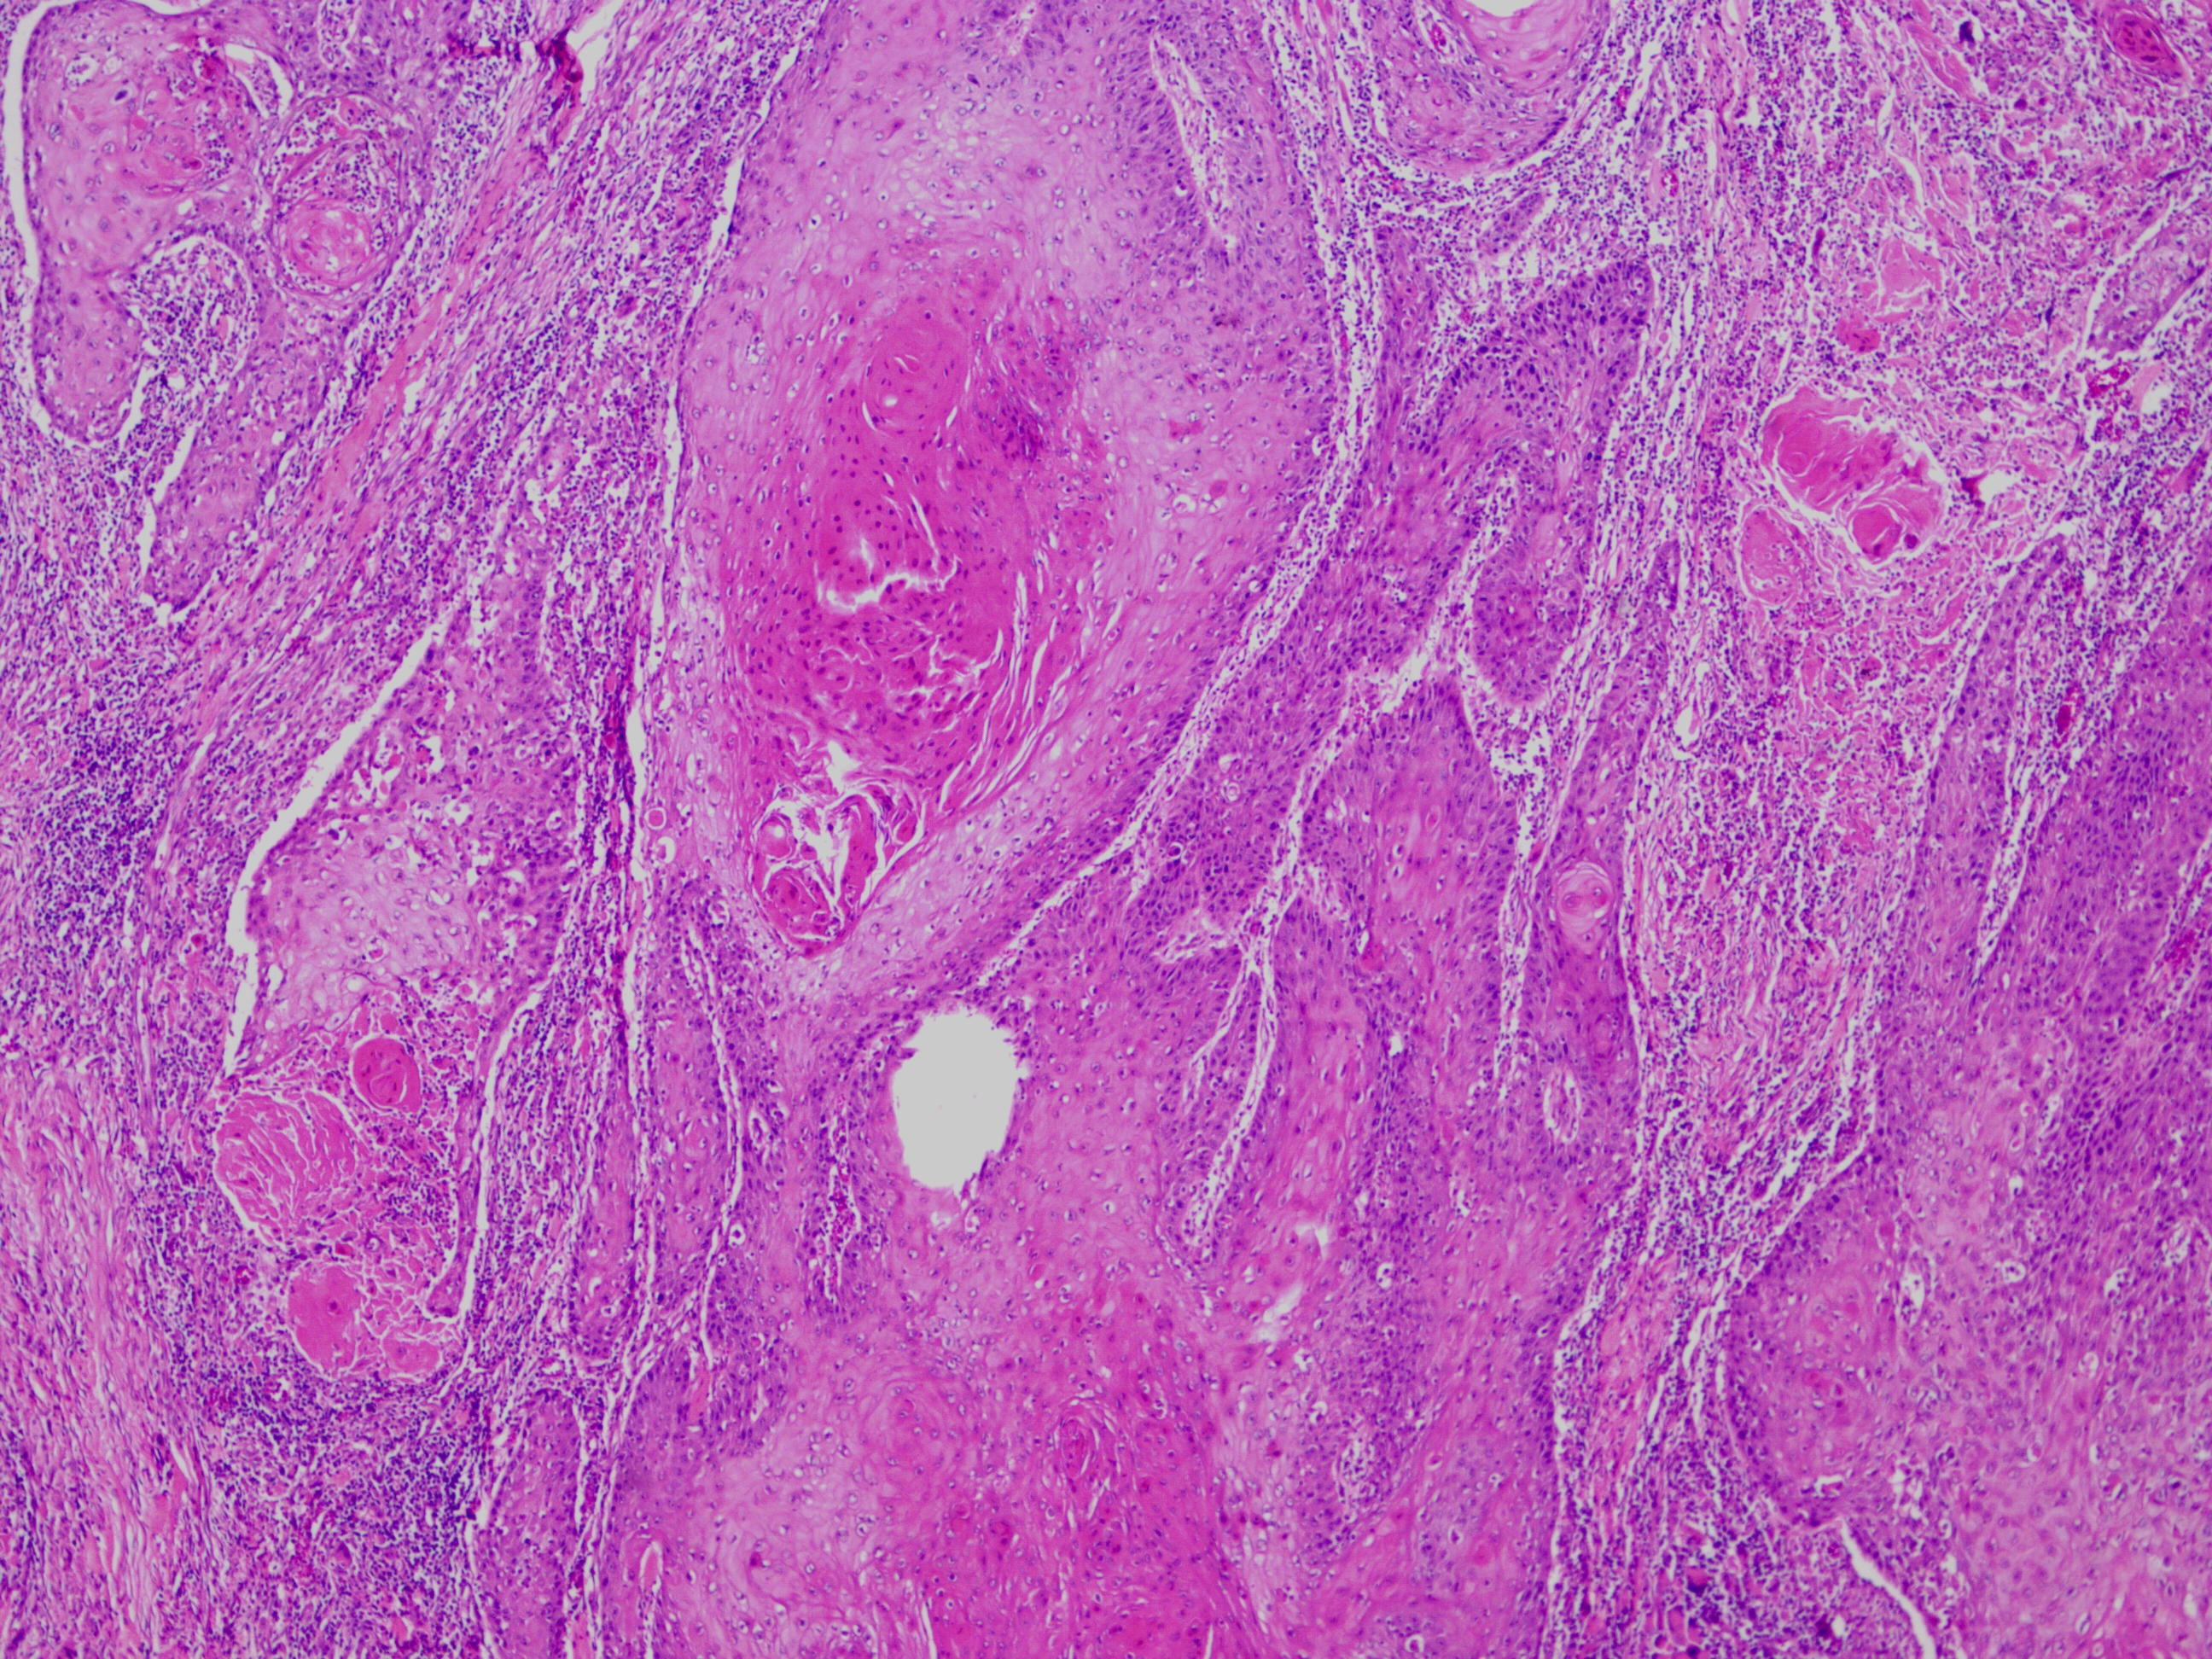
Figure 1. H&E, original magnification ×40.
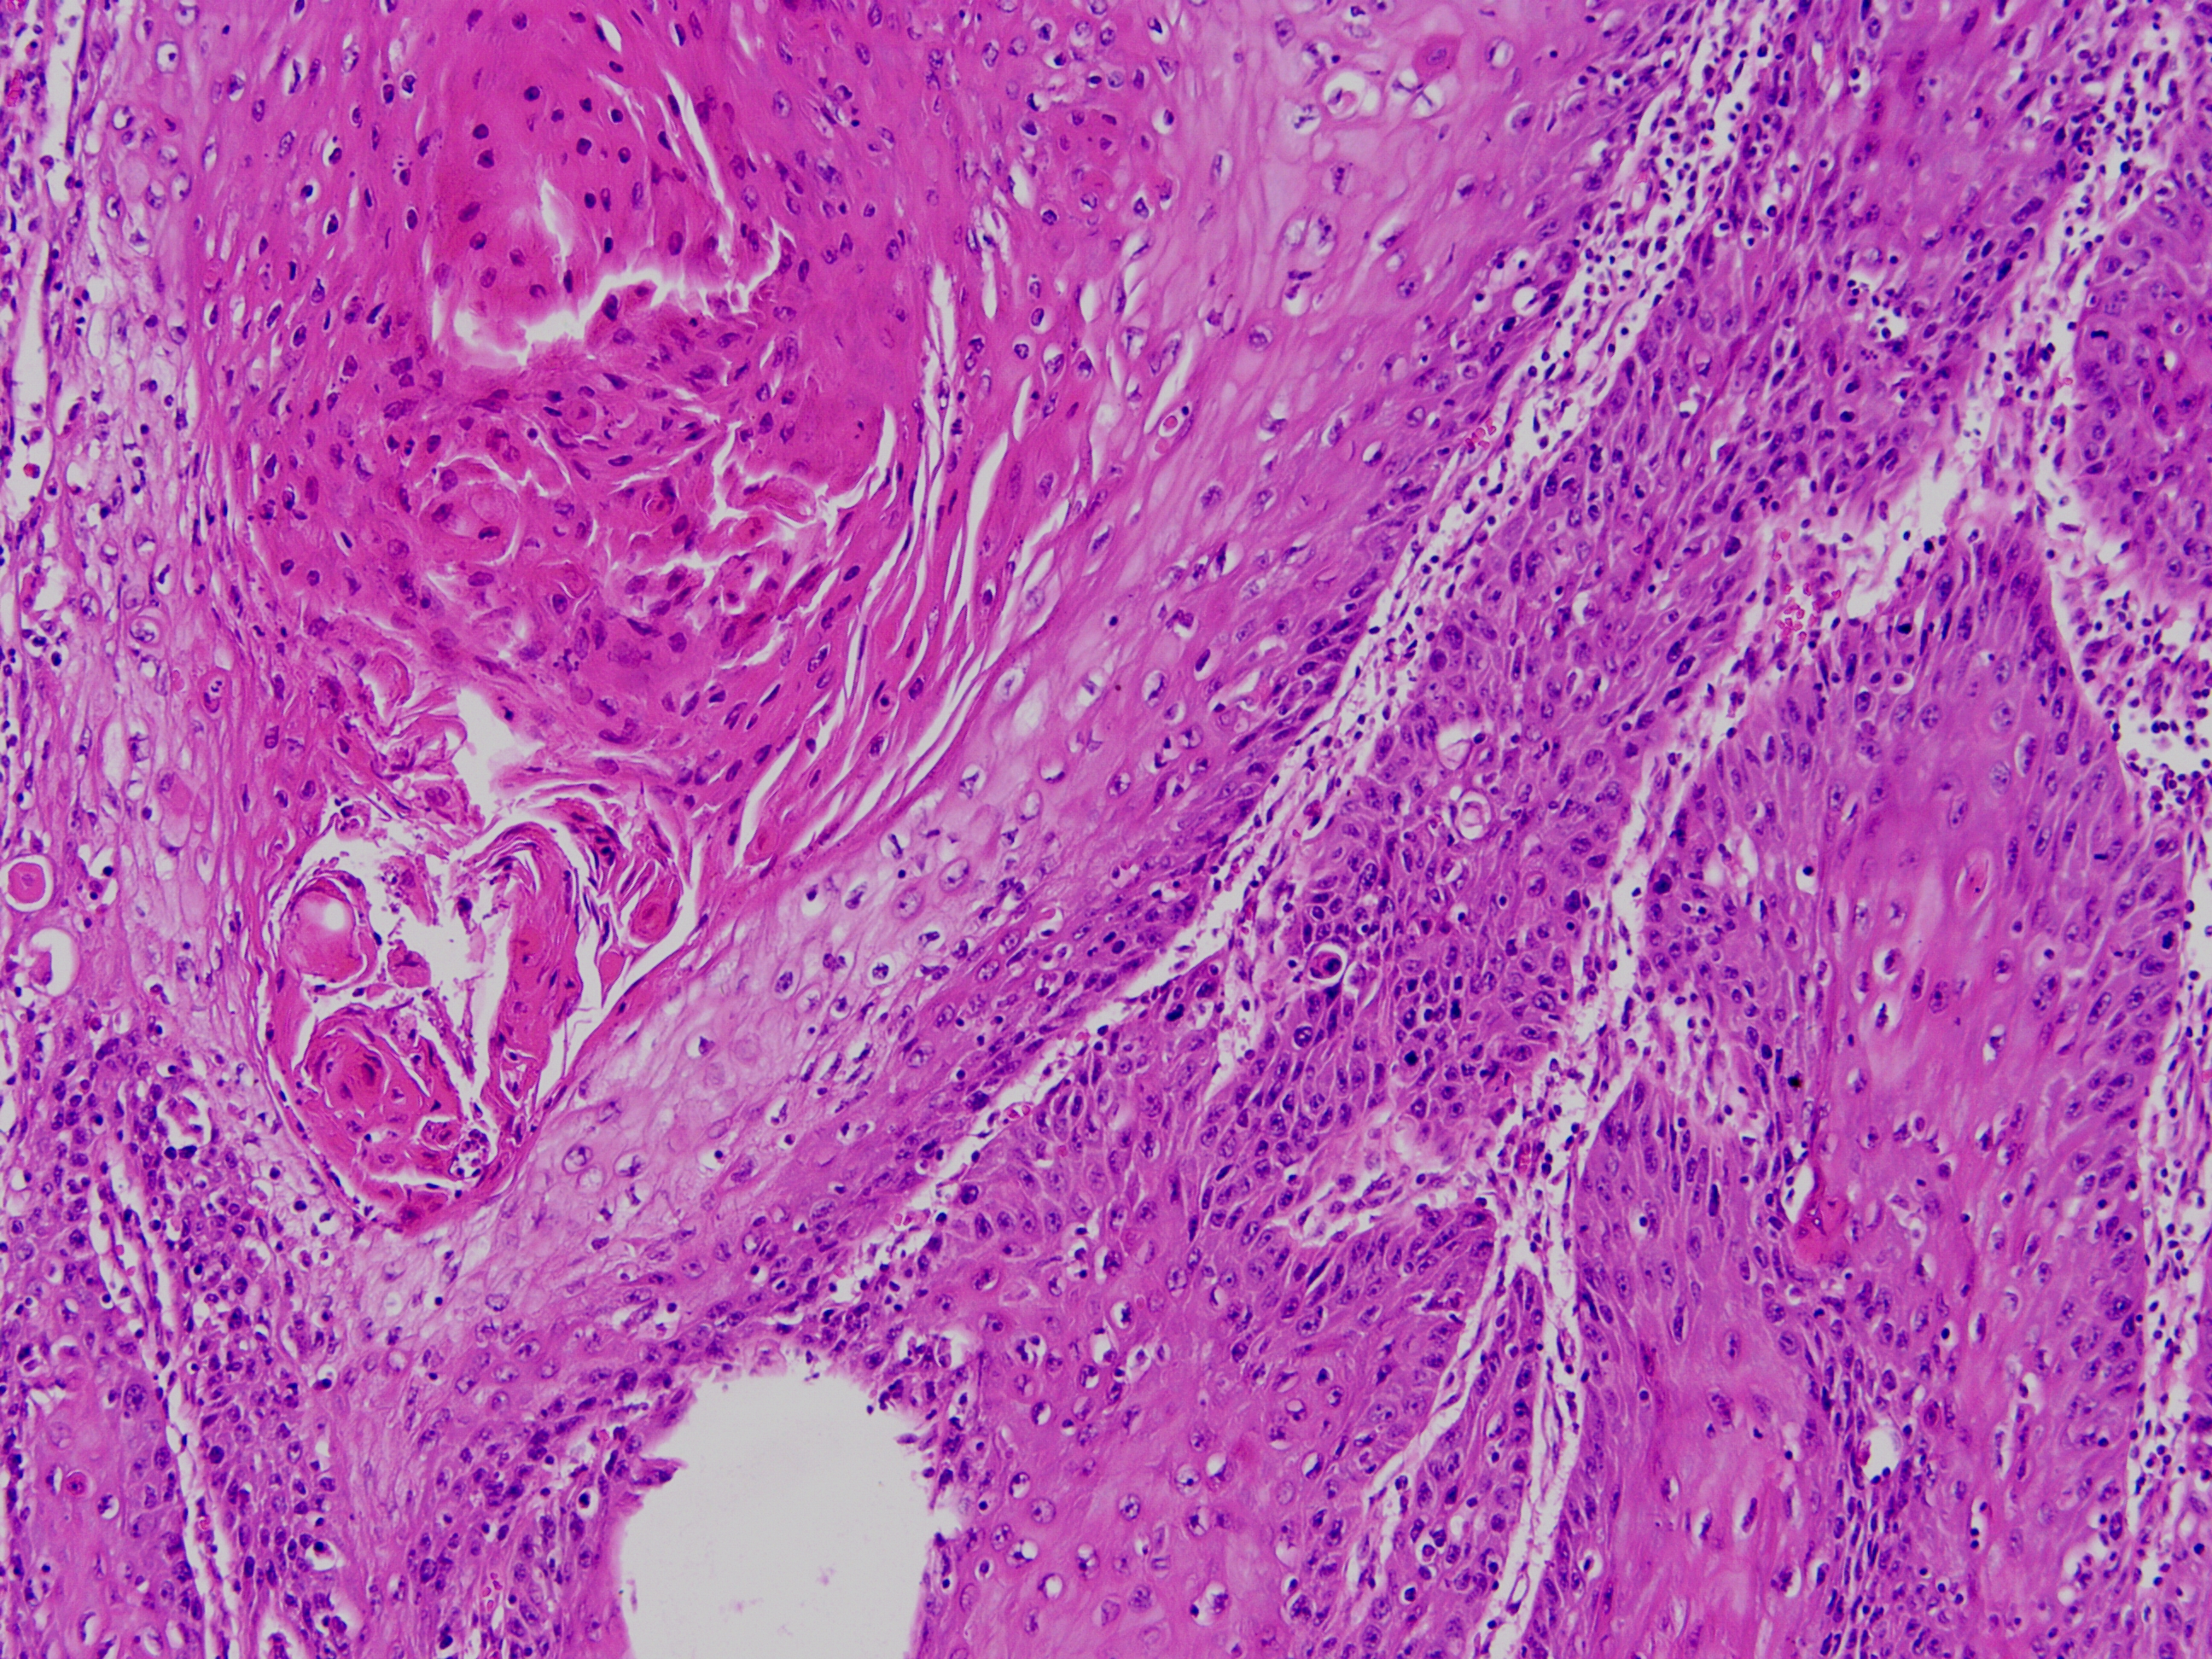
Figure 2. H&E, original magnification ×100.
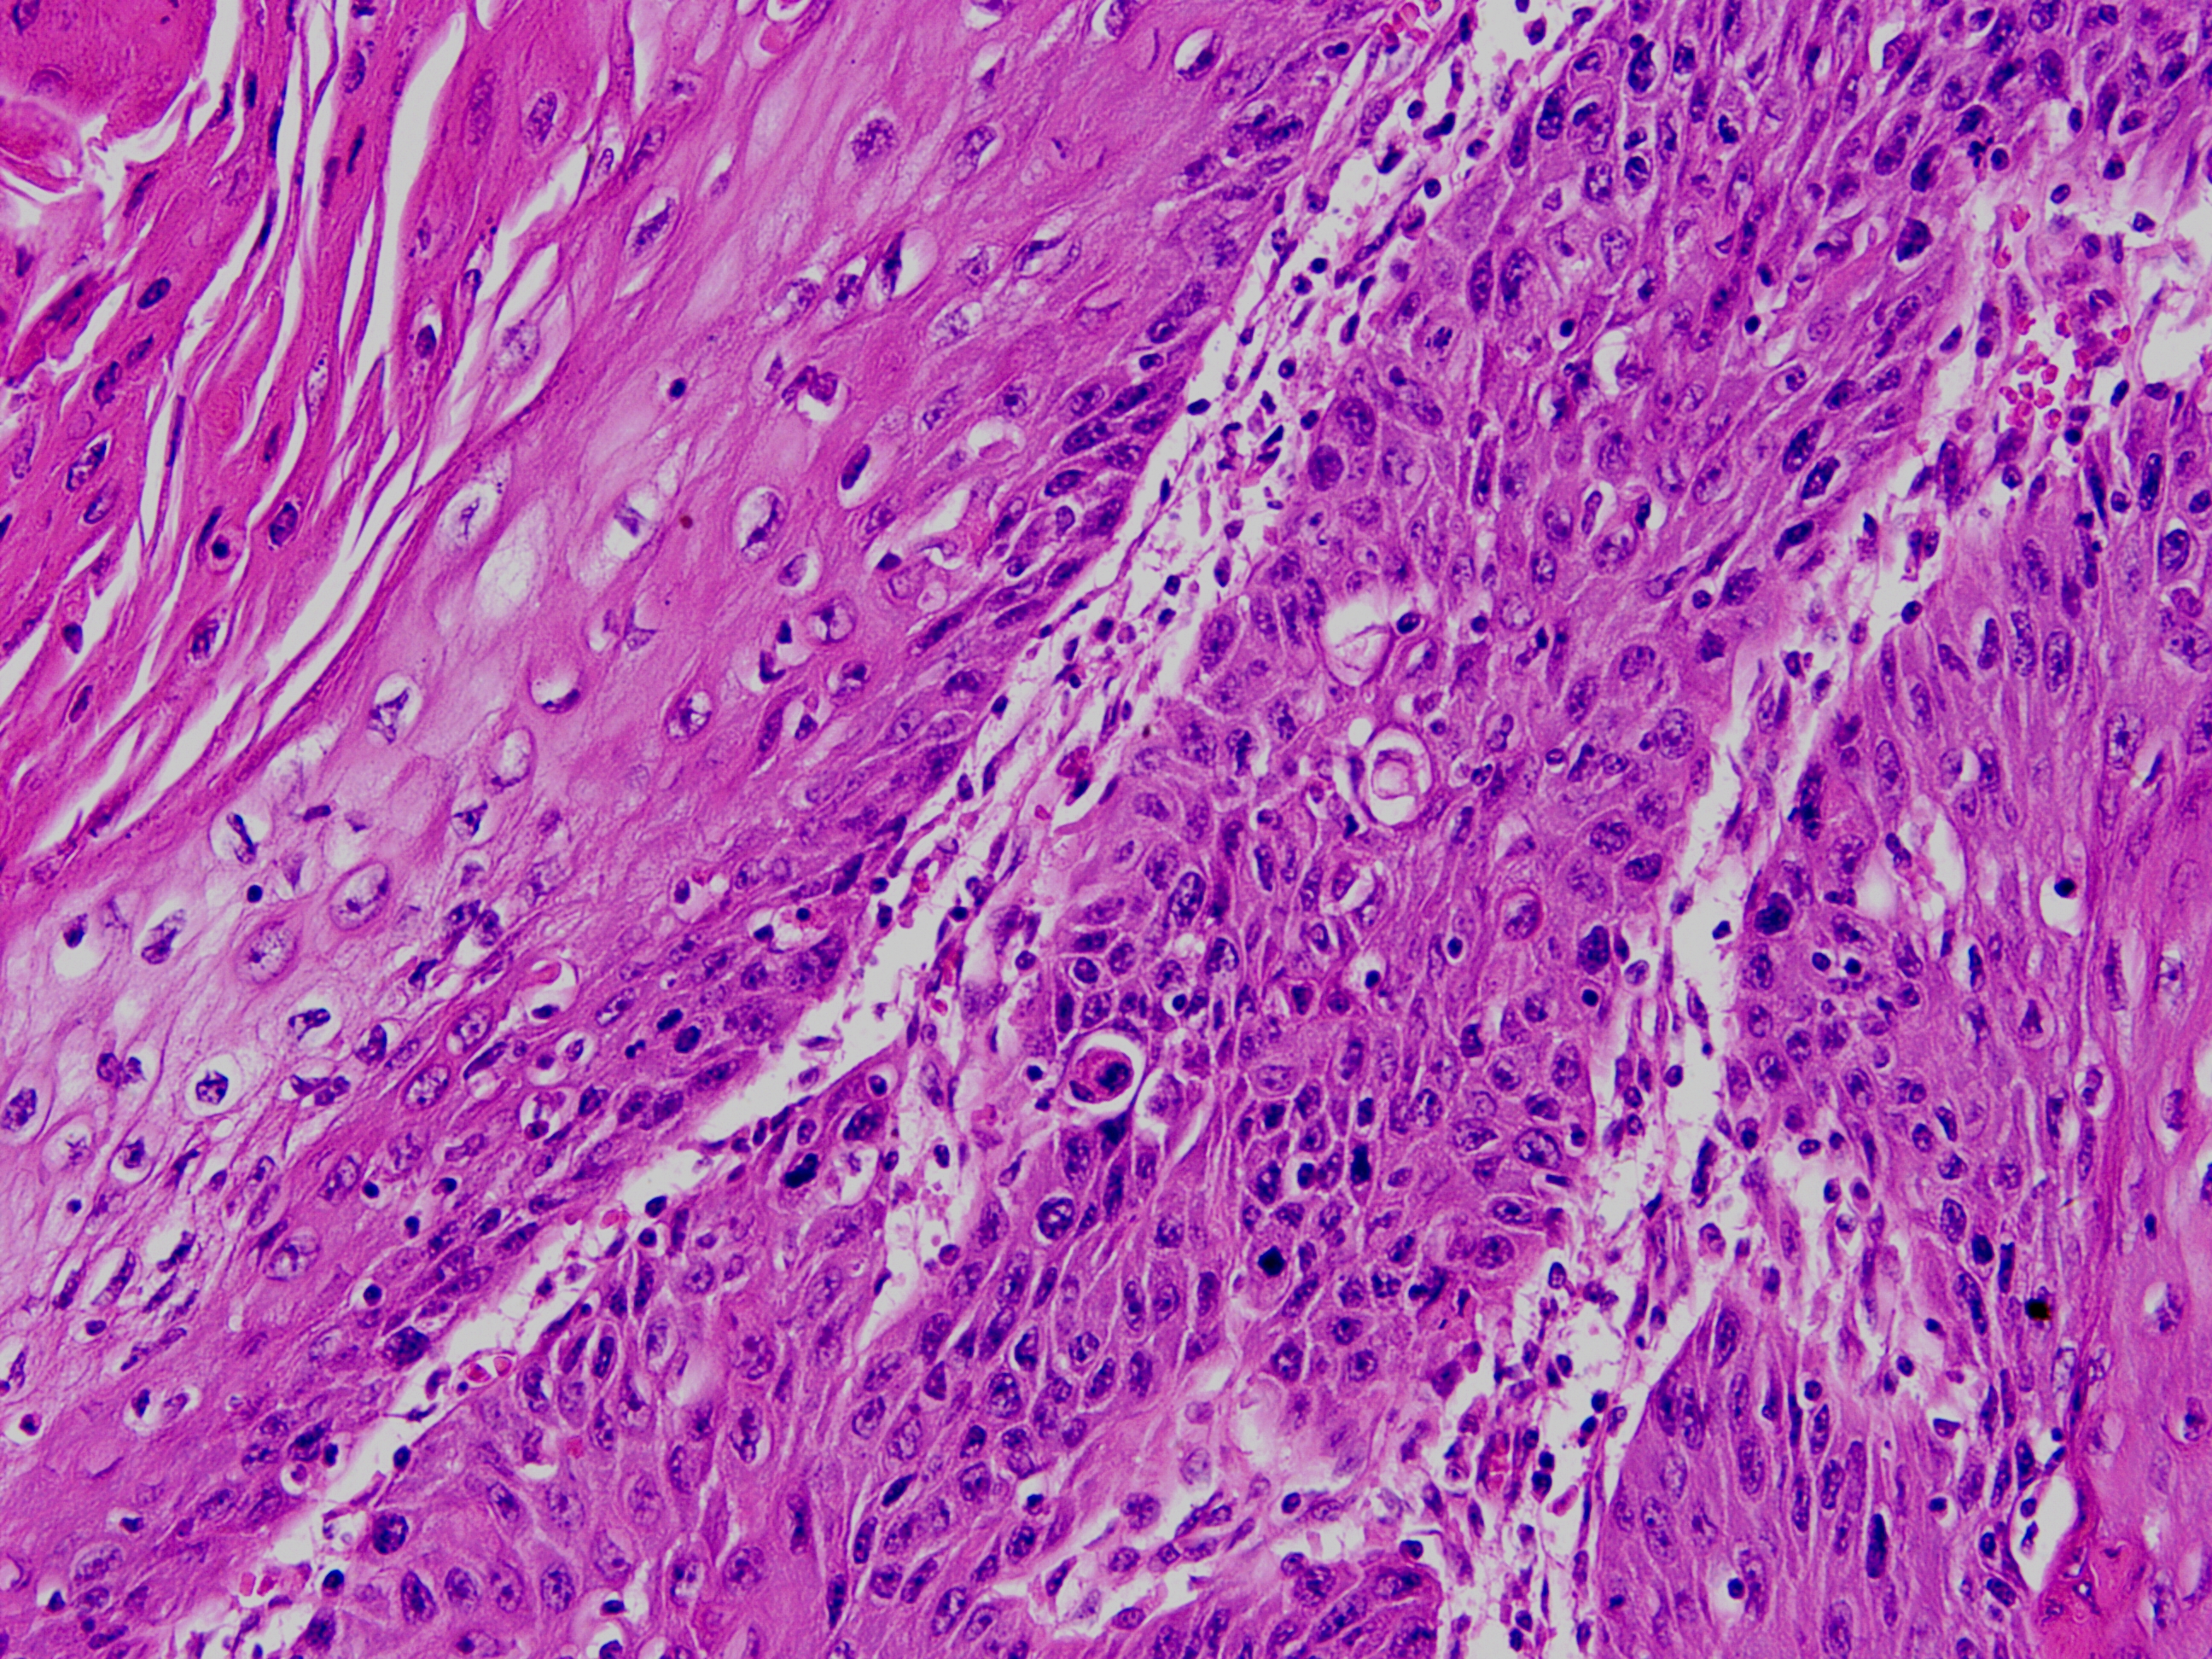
Figure 3. H&E, original magnification ×200.
Formalin-fixed, paraffin-embedded tissue from the gingiva or jaw, stained with H&E; three views of one area from the central part of the tumor.
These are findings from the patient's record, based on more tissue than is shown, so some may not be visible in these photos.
The tumor was diagnosed as squamous cell carcinoma, well differentiated. The record does not list perineural invasion, intravascular tumor emboli or regional lymph node metastasis. The surgical margin was clear of tumor.